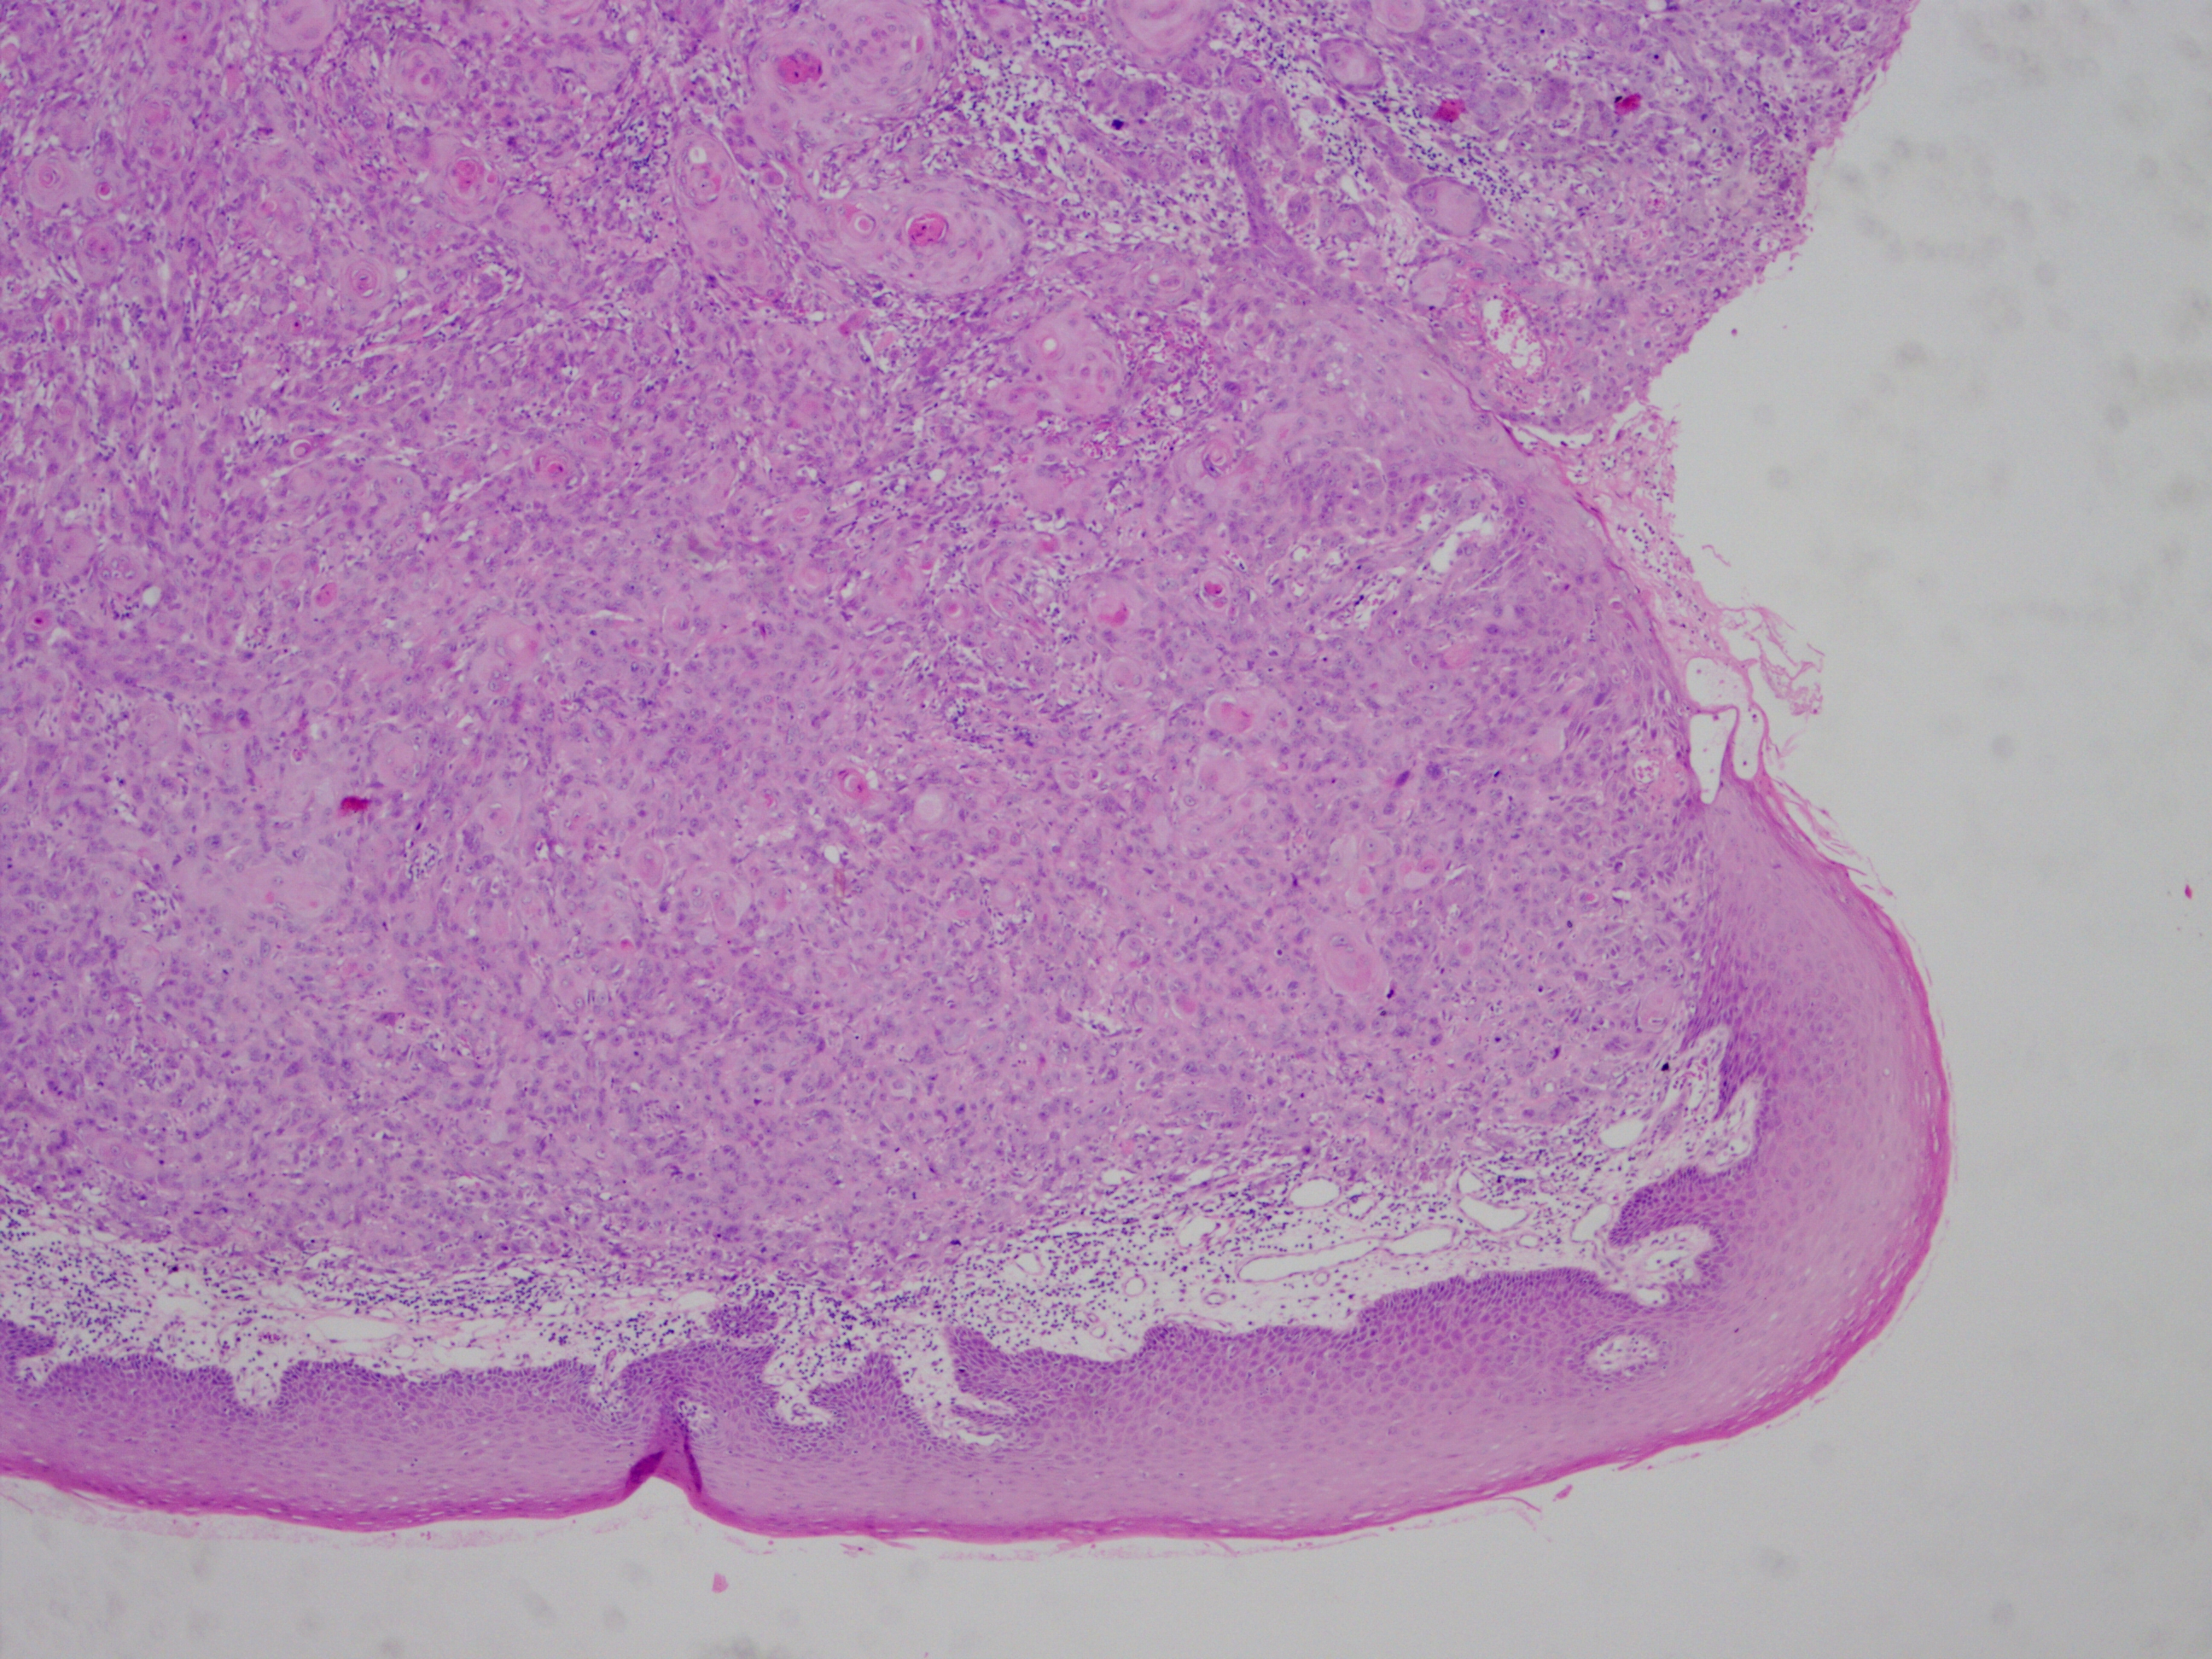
(H&E, original magnification ×40)
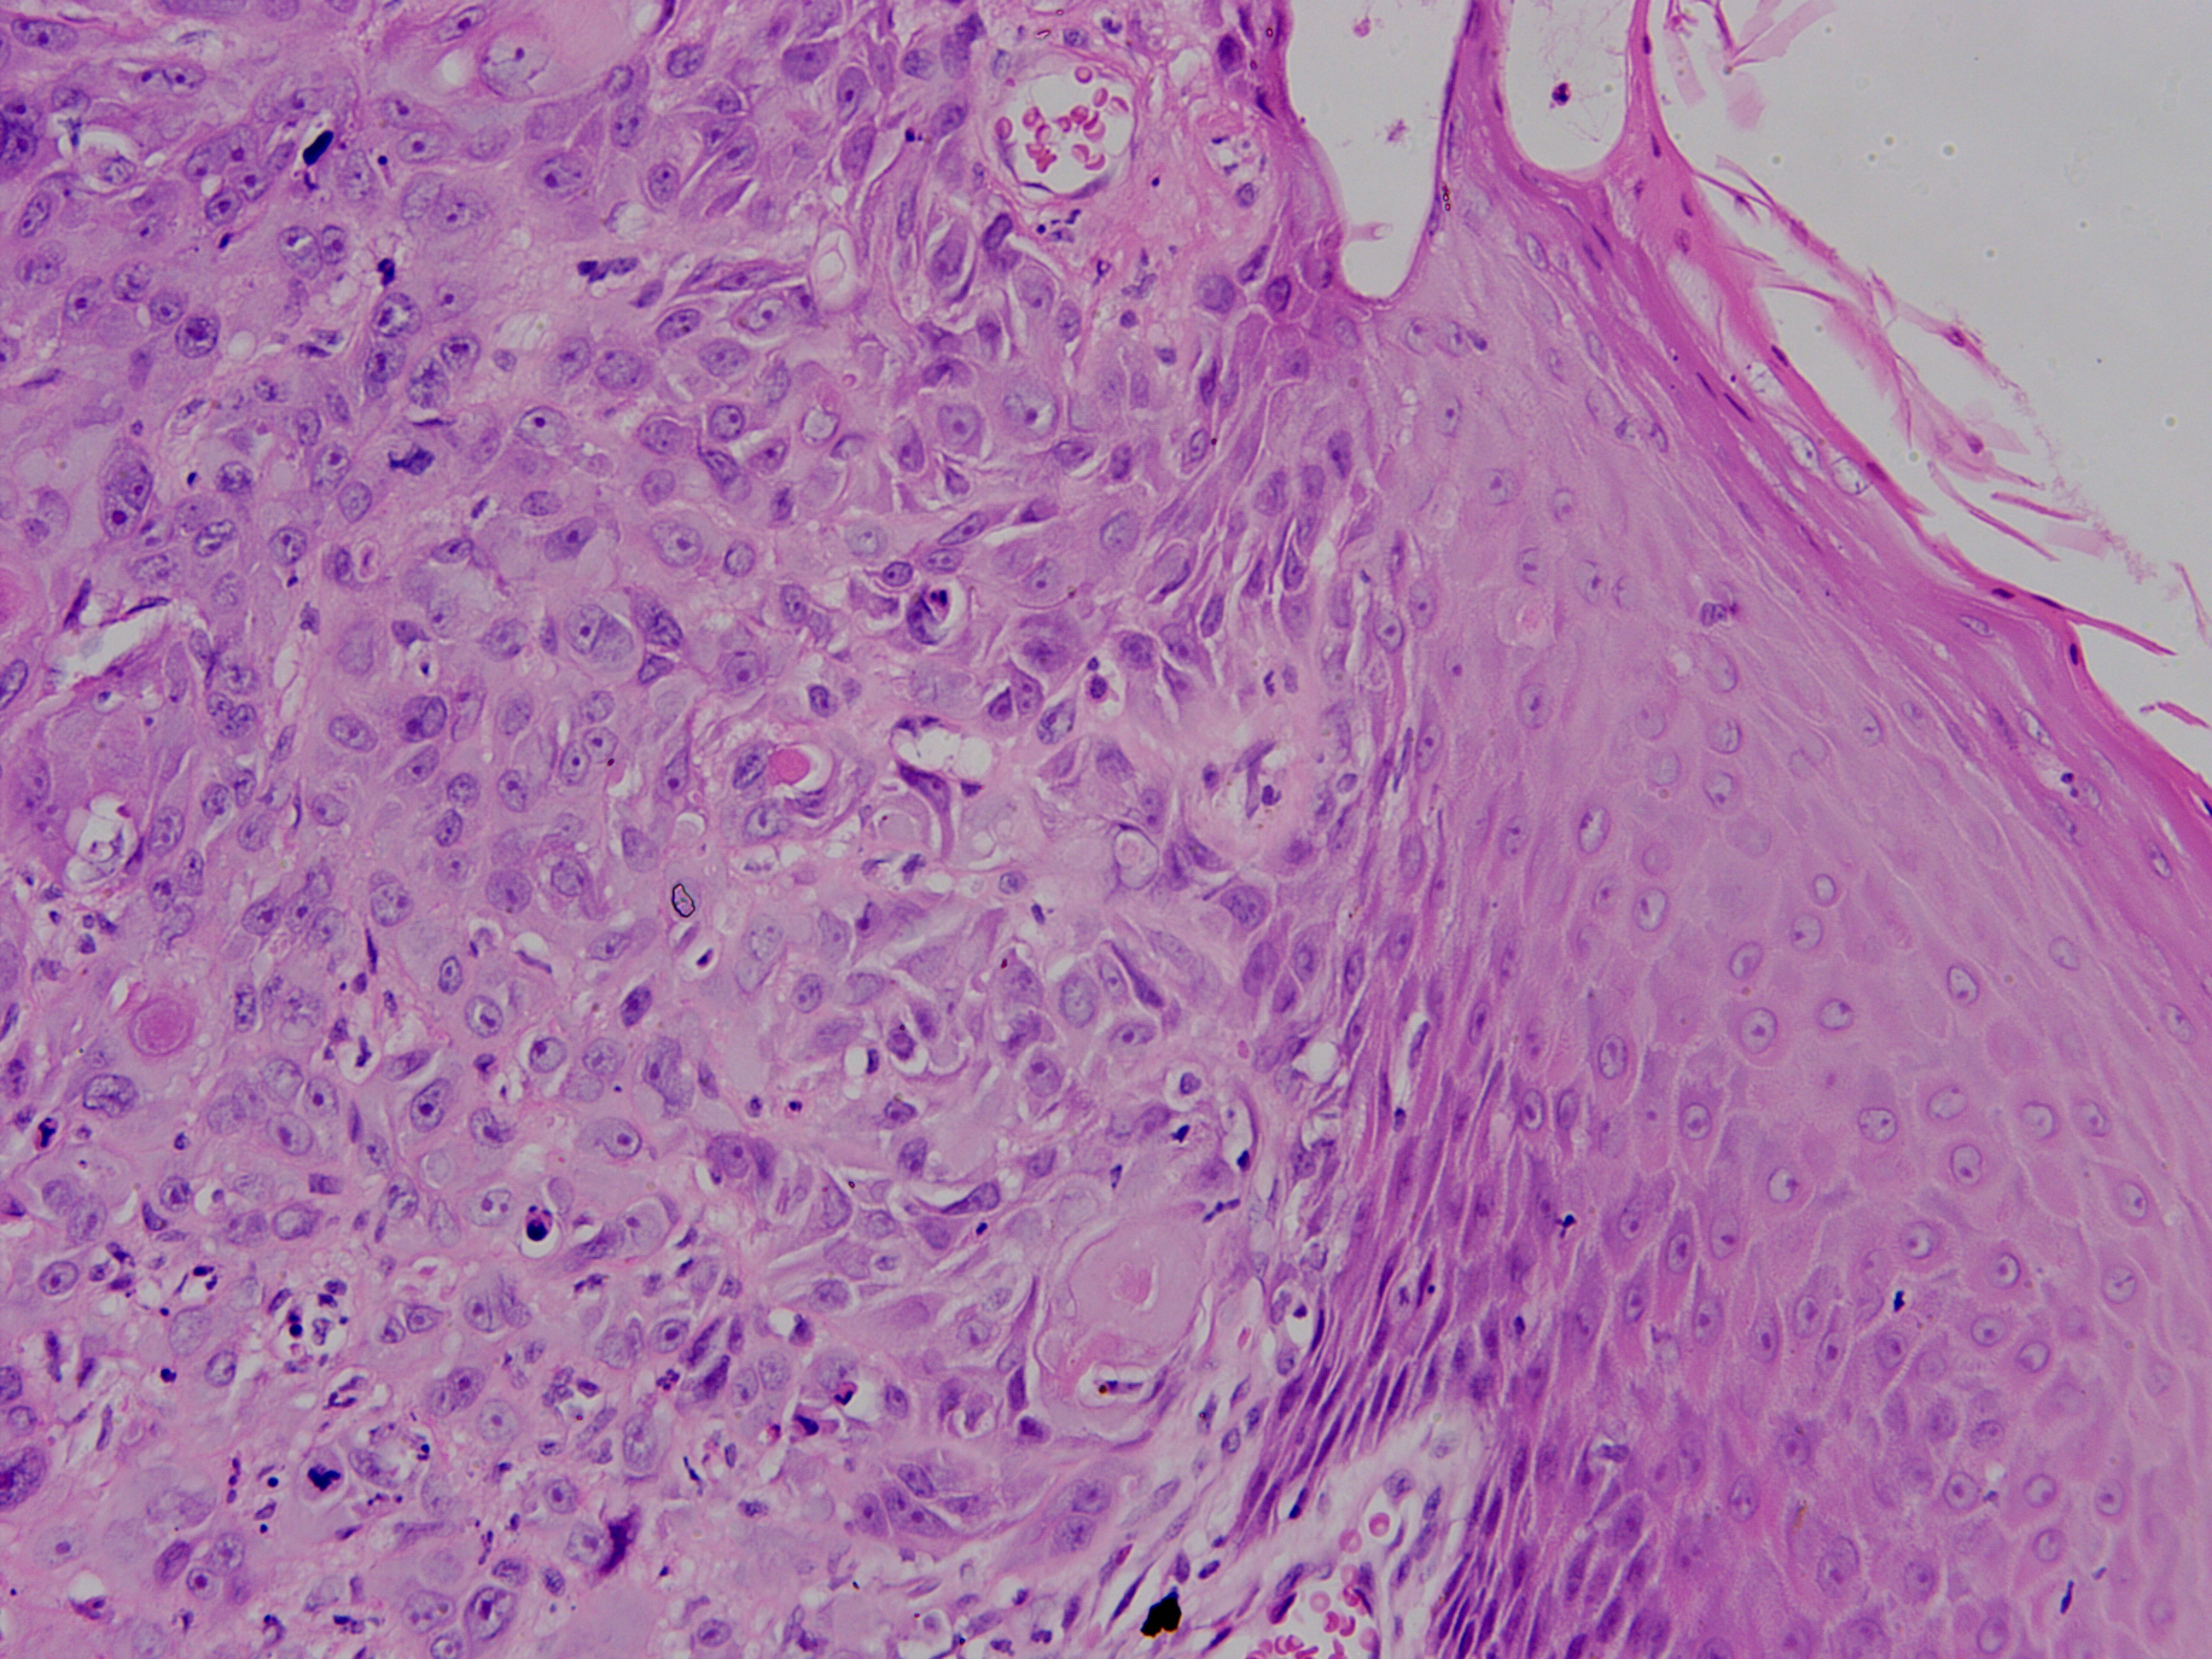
(H&E, original magnification ×200)
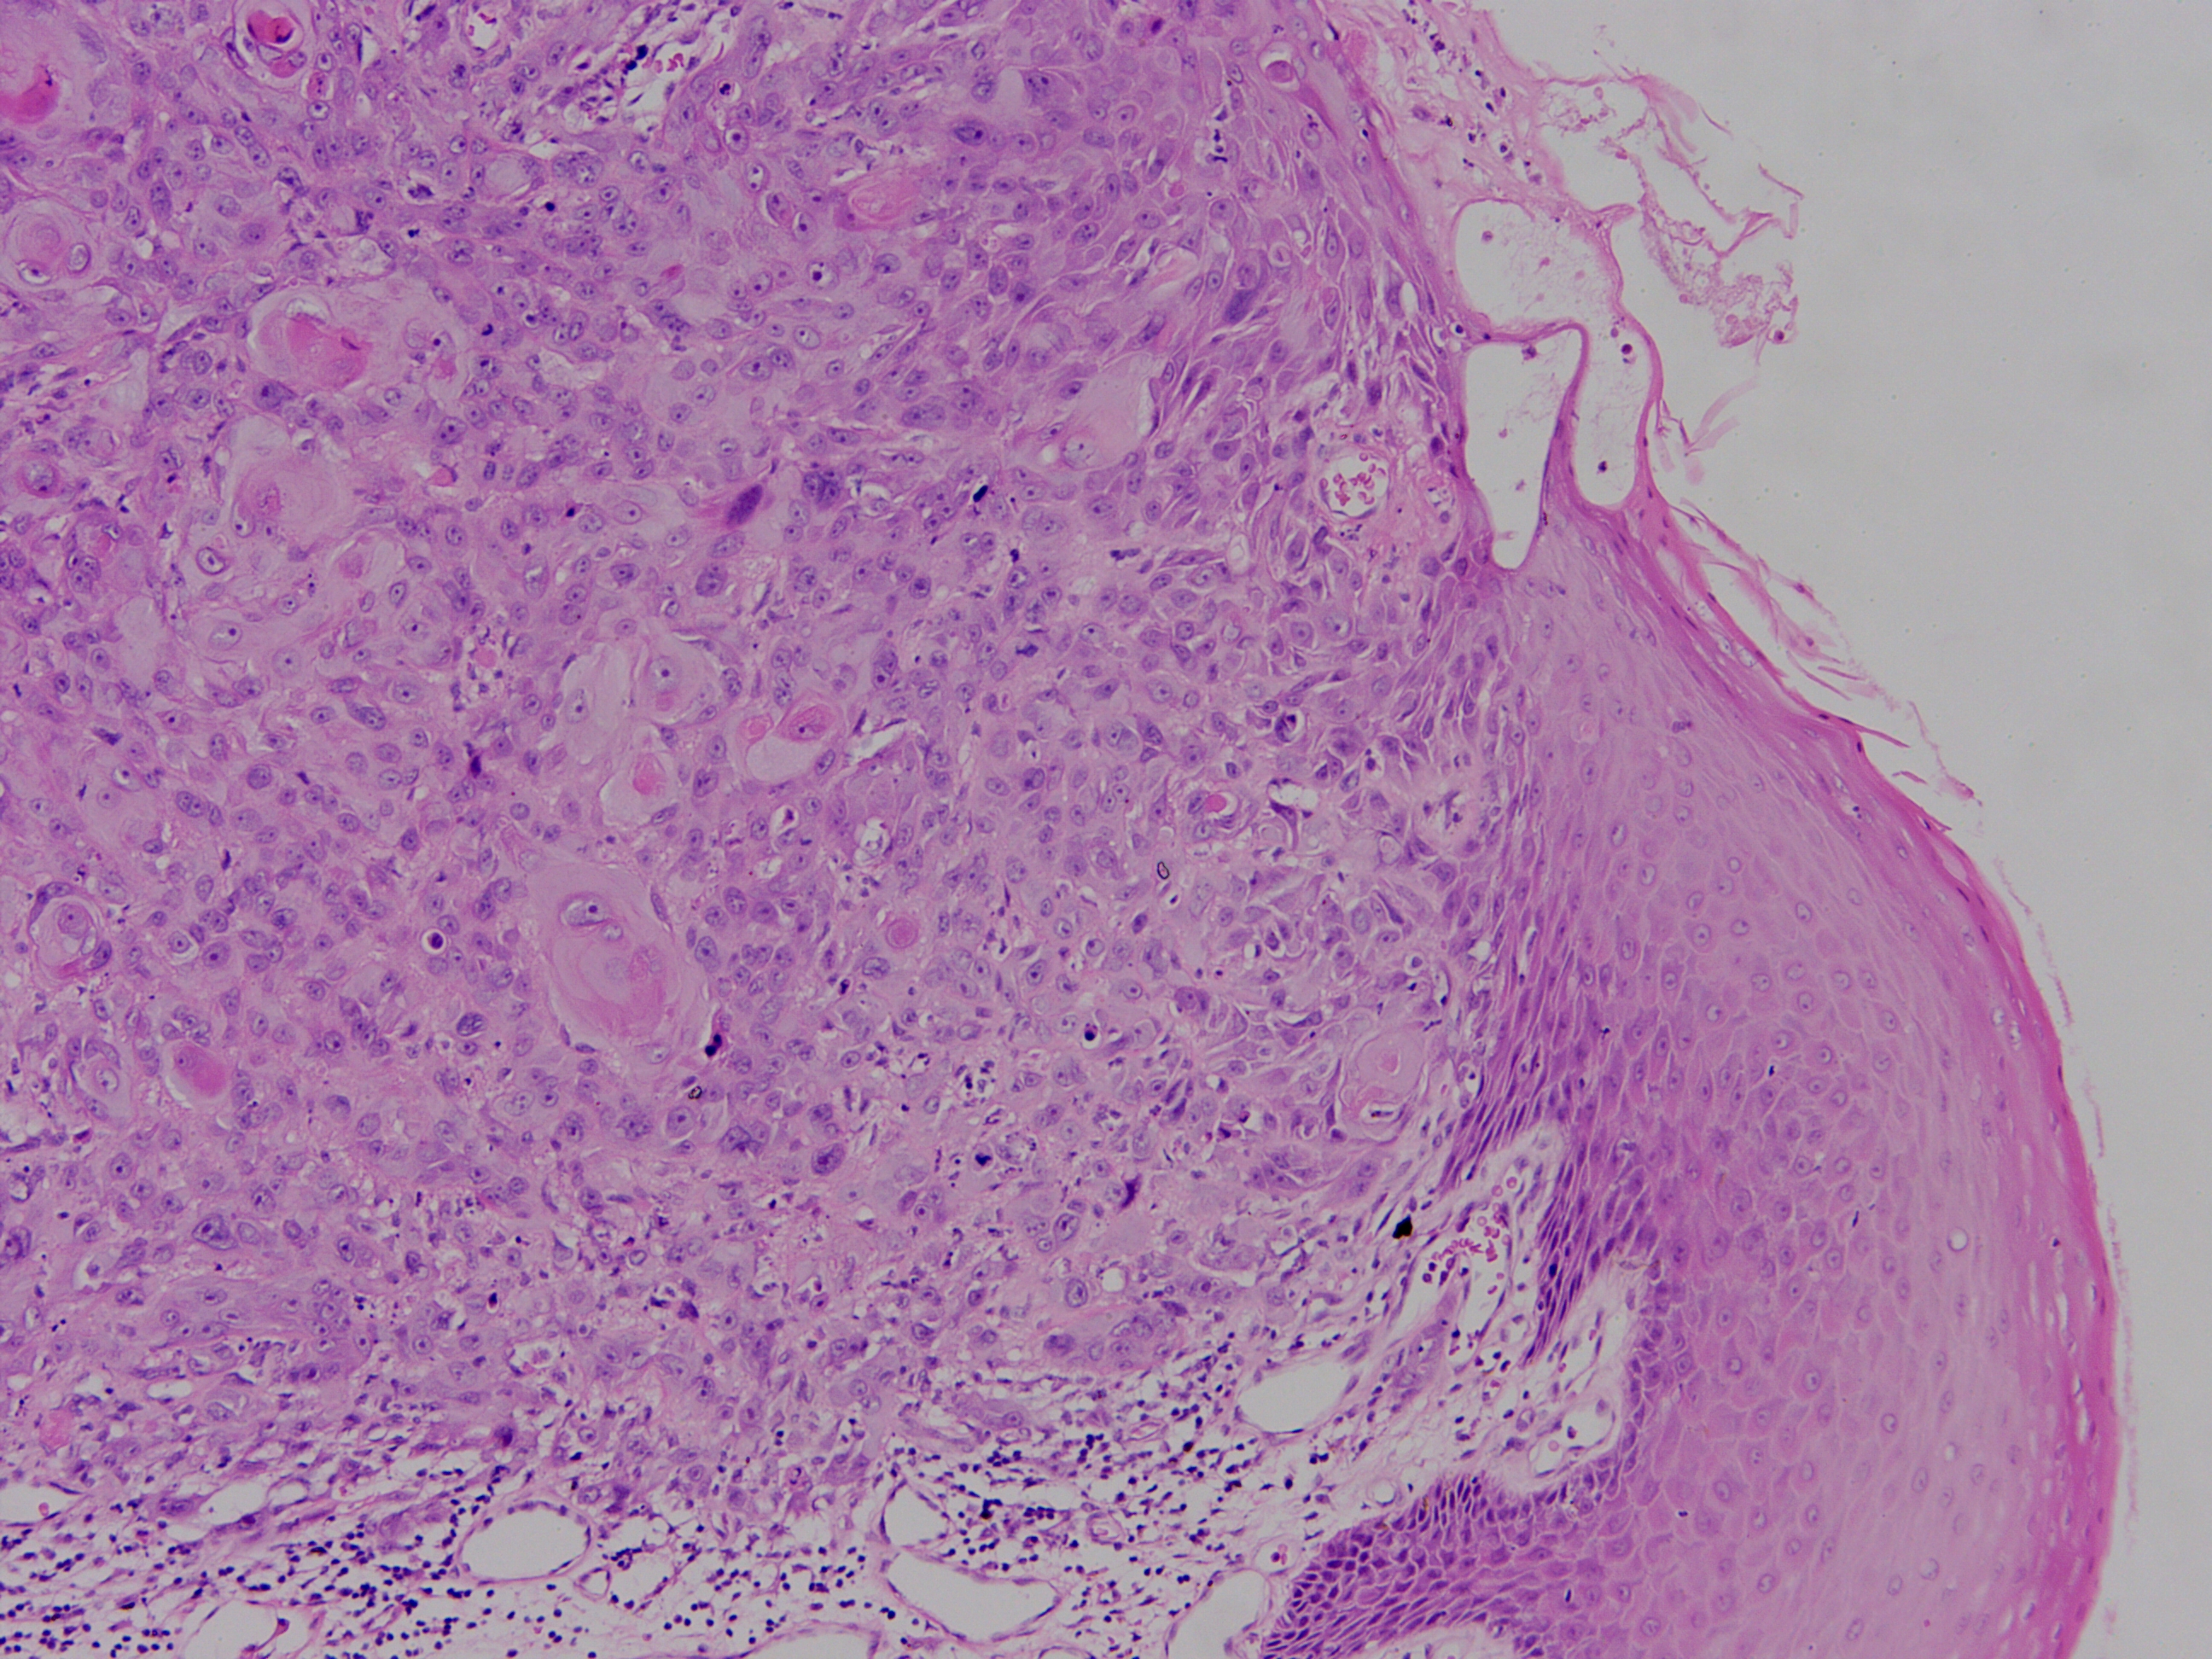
(H&E, original magnification ×100)
H&E section from the tongue showing the tumor.
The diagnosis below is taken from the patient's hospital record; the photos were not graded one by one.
{
  "diagnosis": "squamous cell carcinoma",
  "differentiation": "moderately differentiated"
}